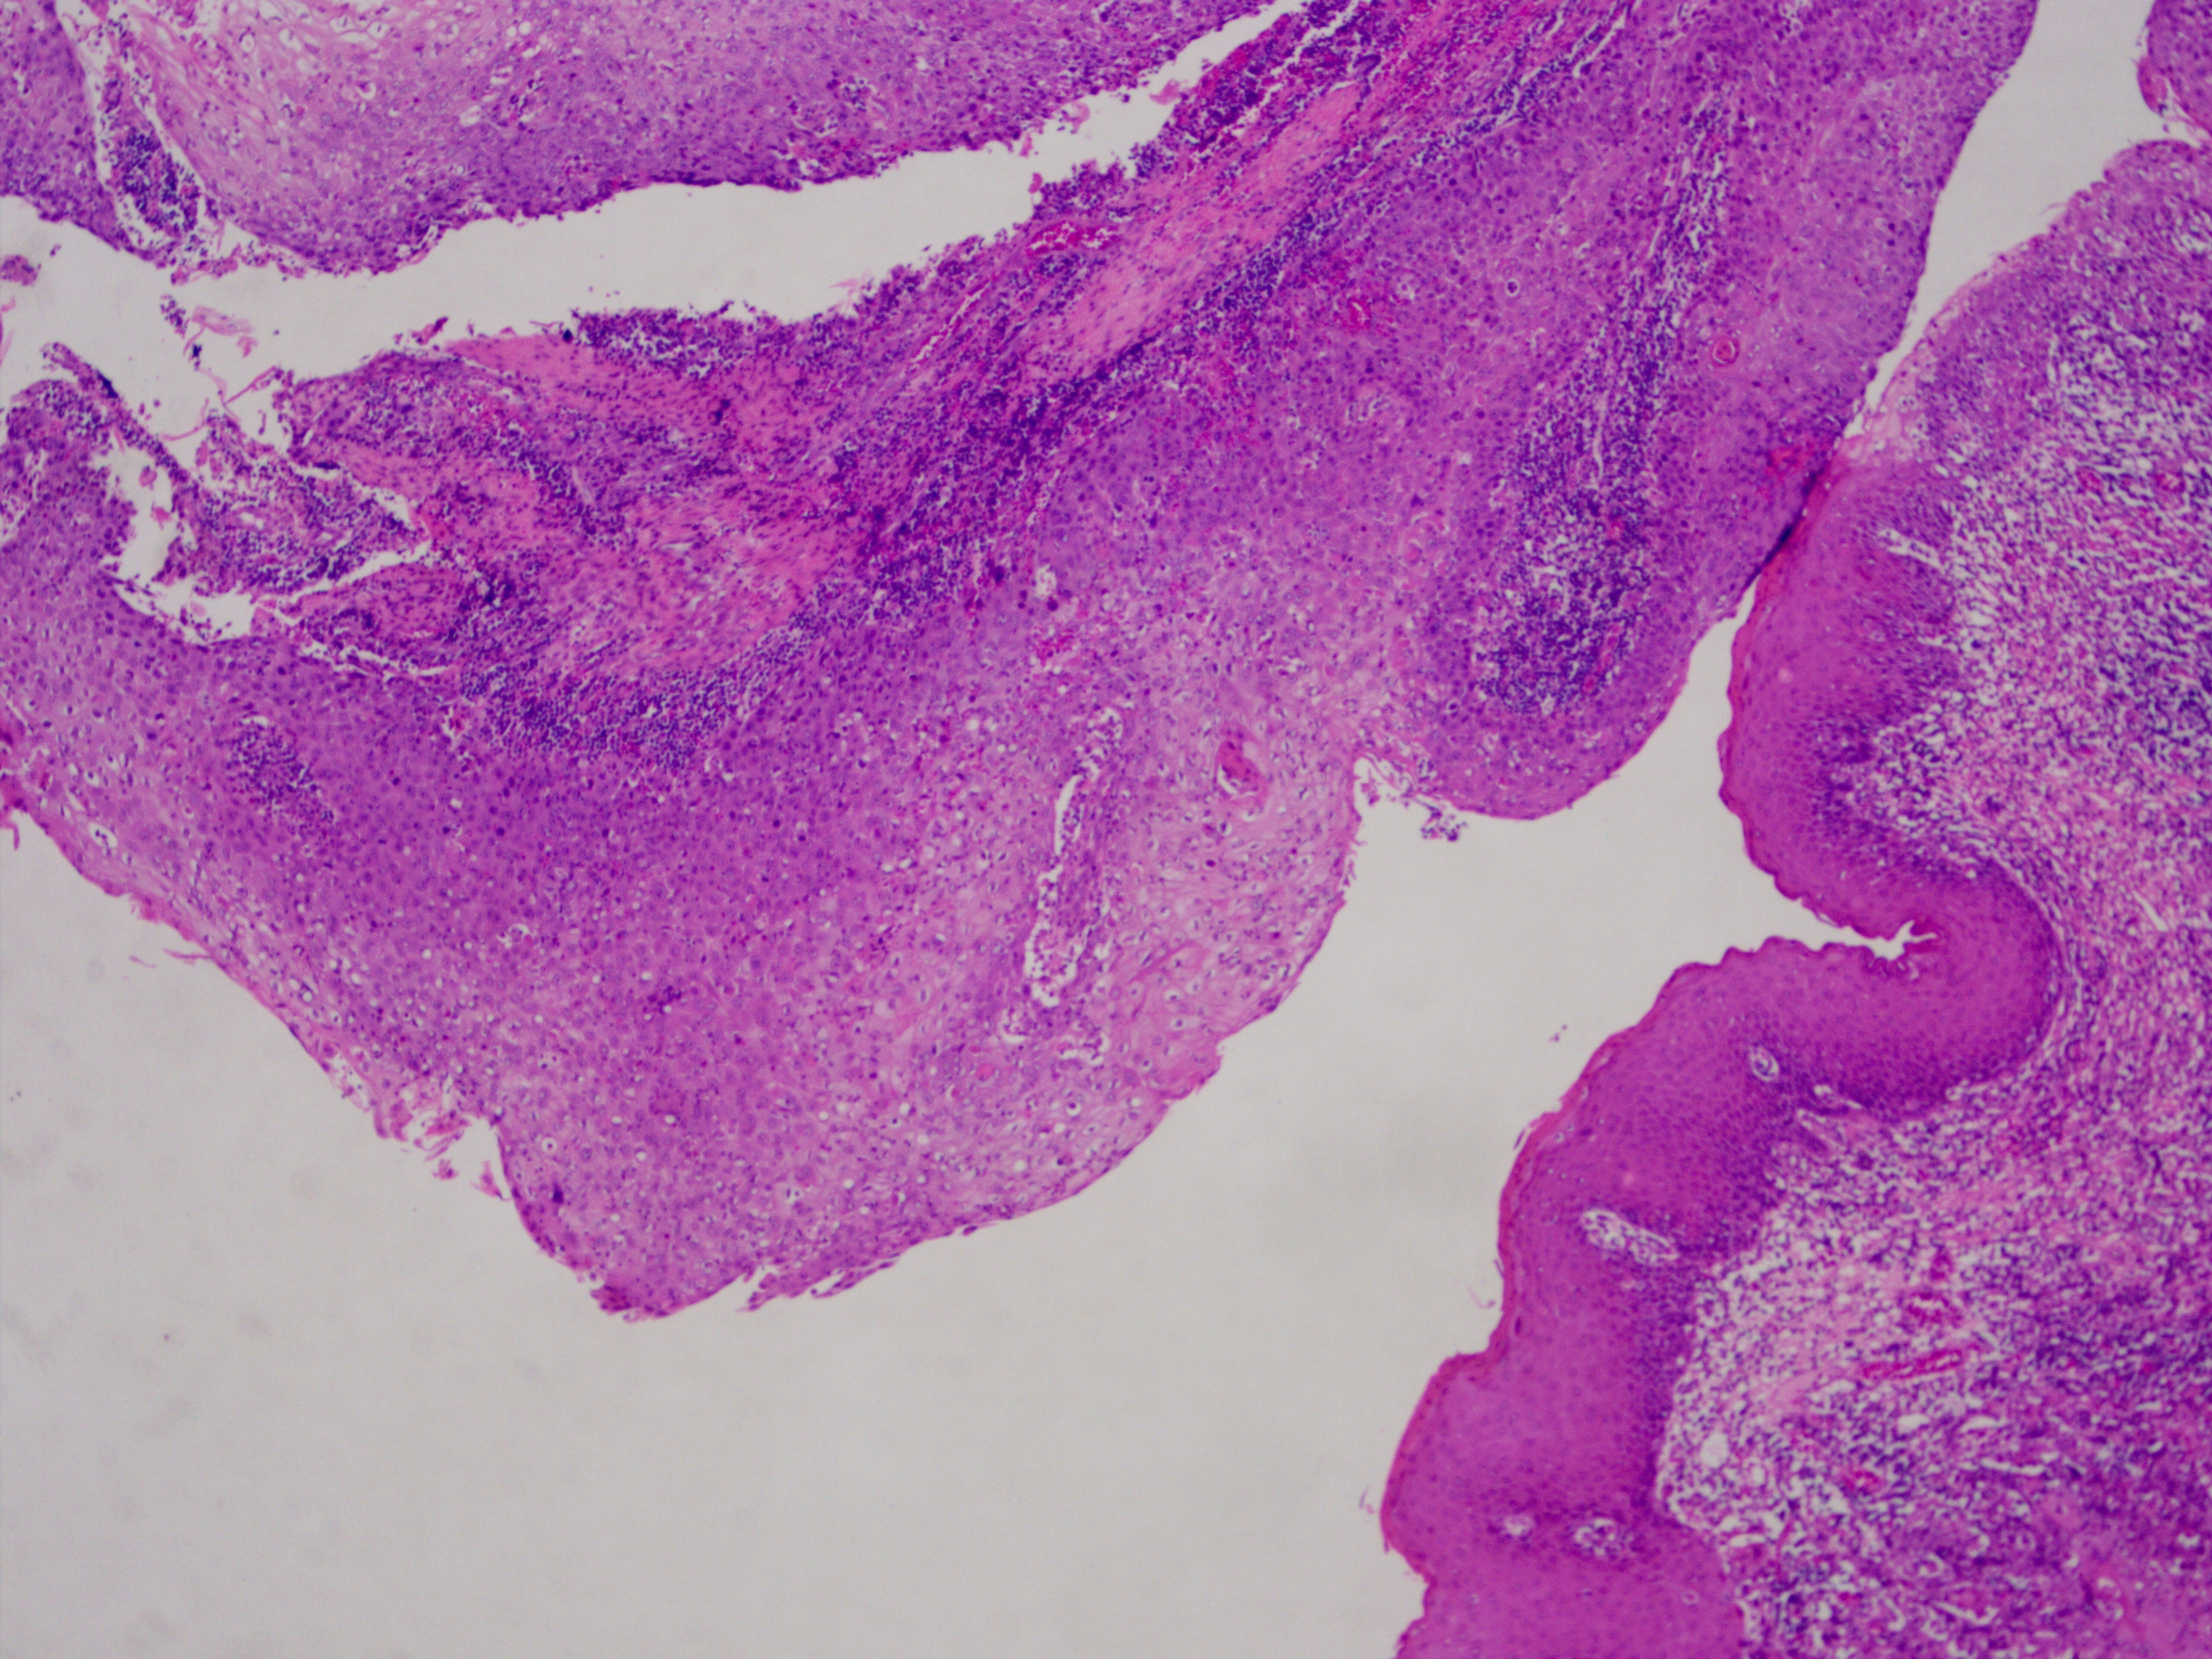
Figure 1. H&E, ×40.
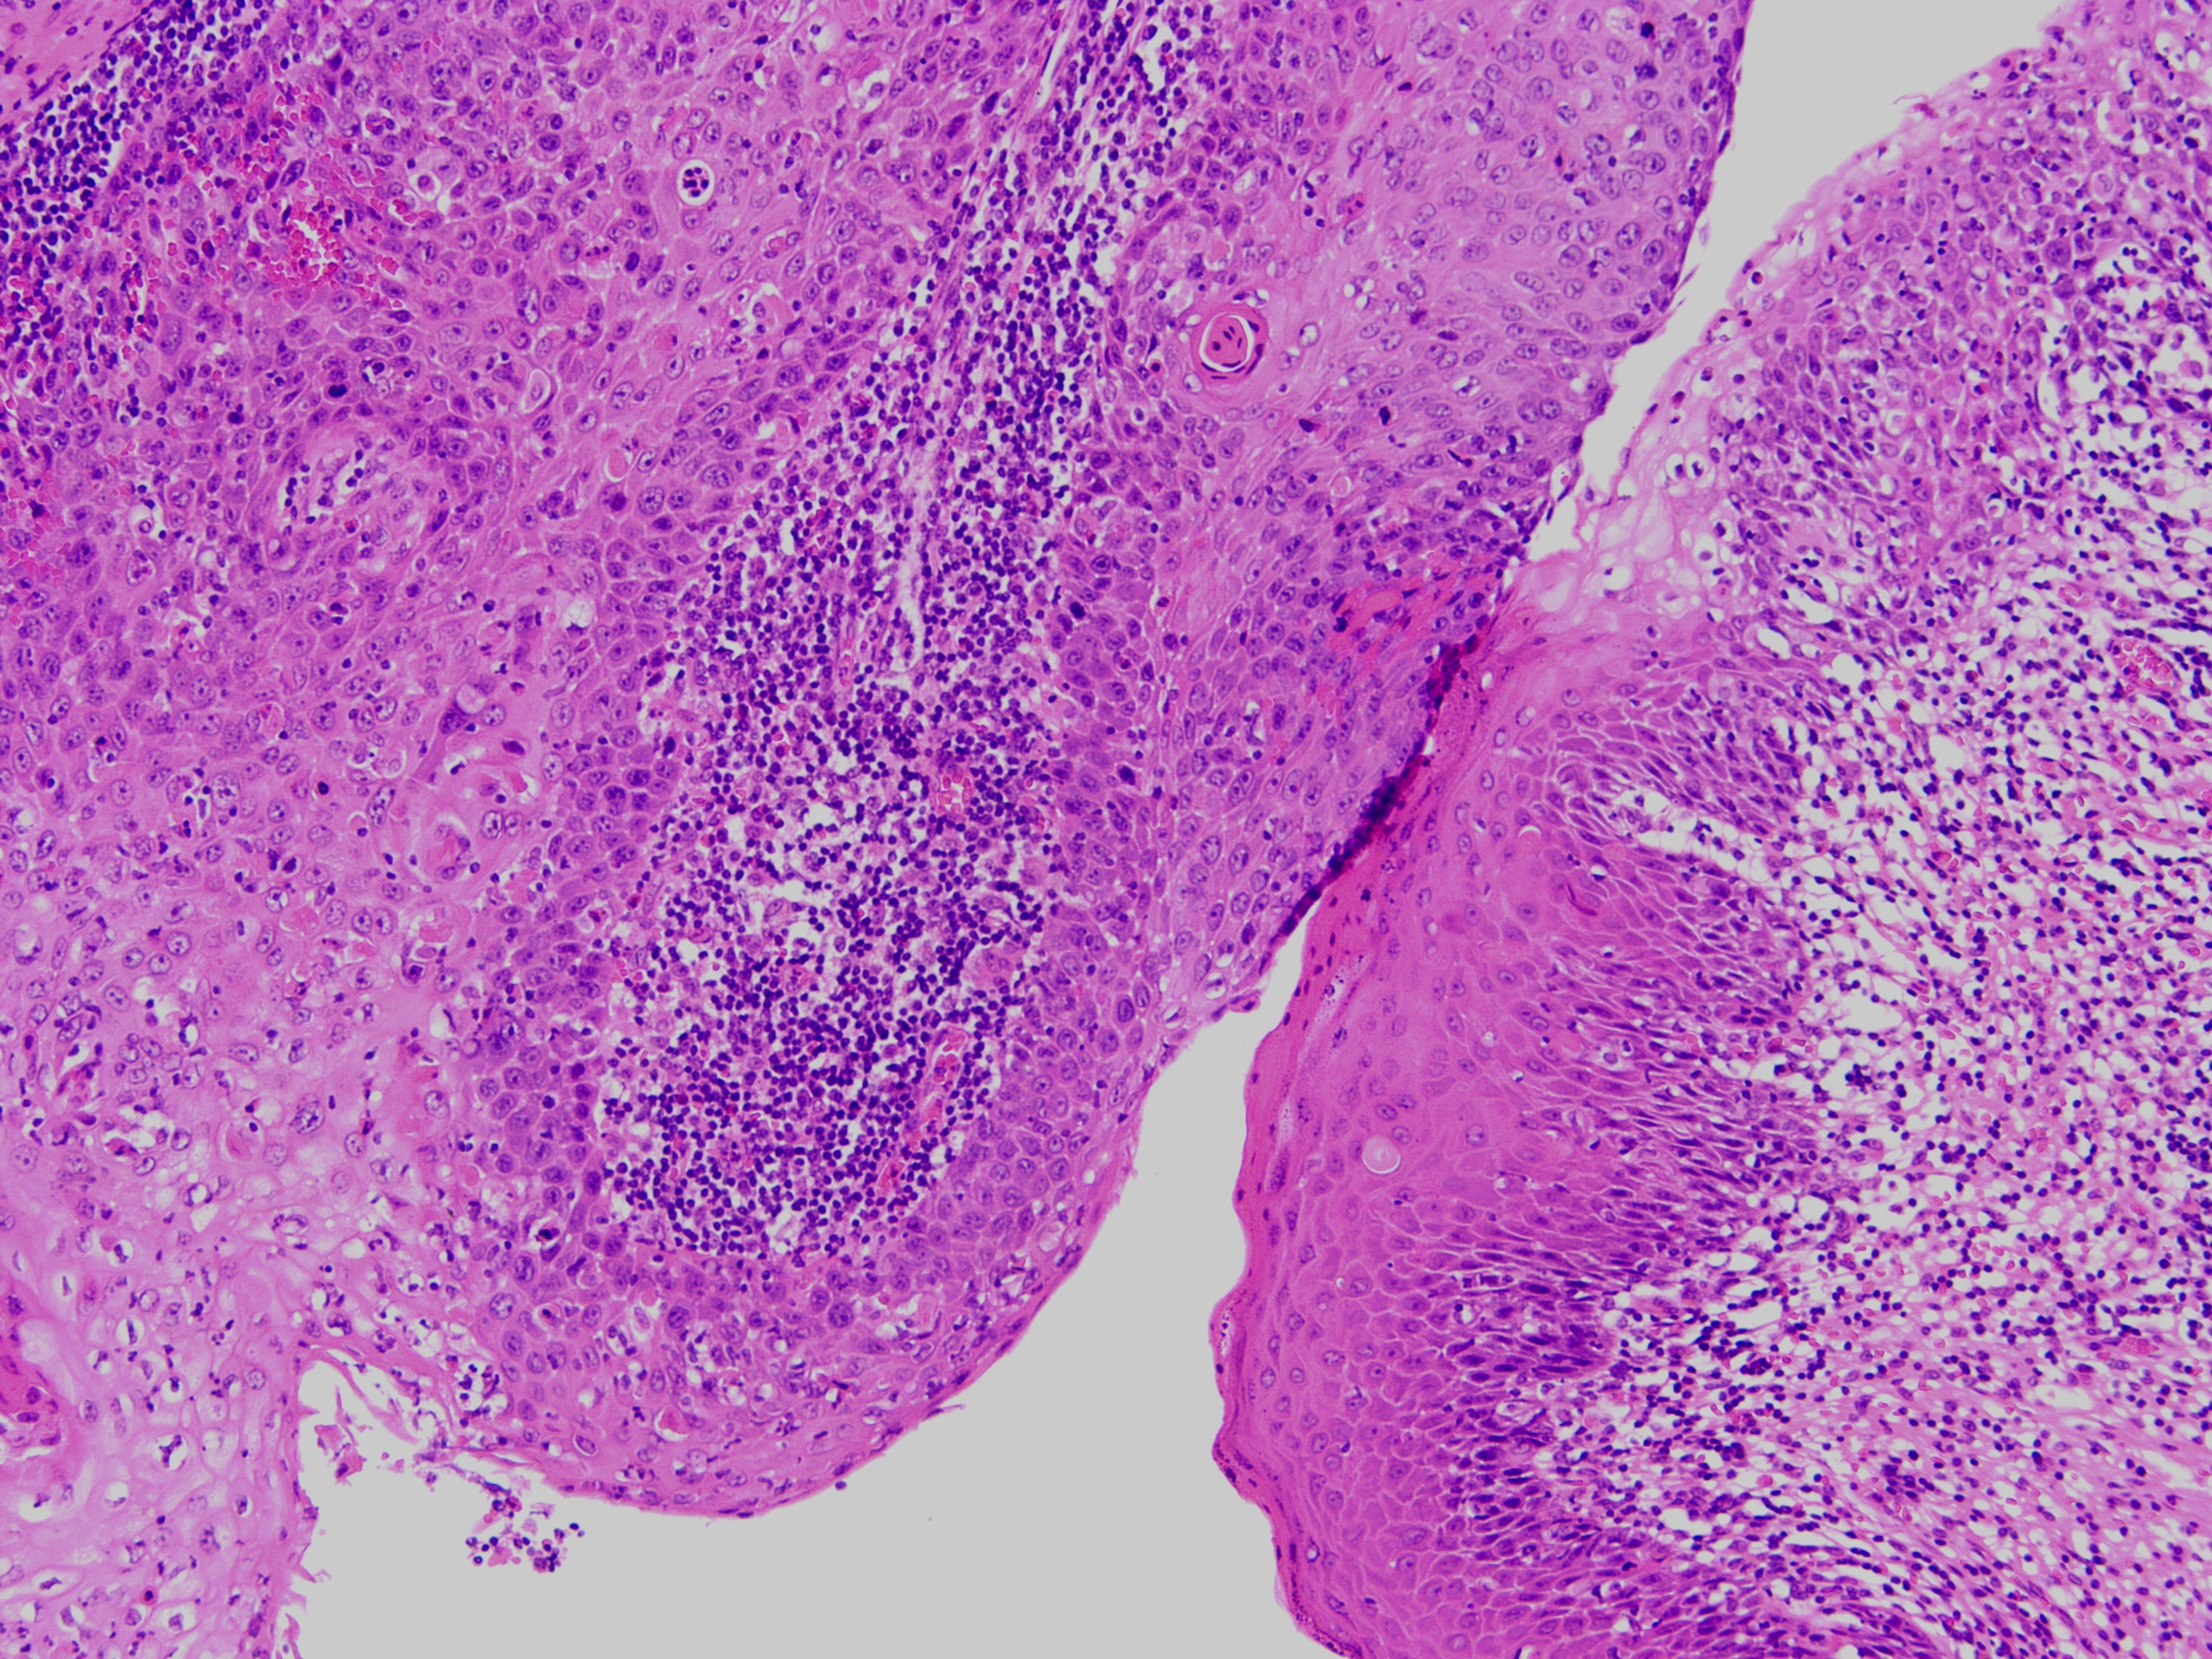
Figure 2. H&E, ×100.
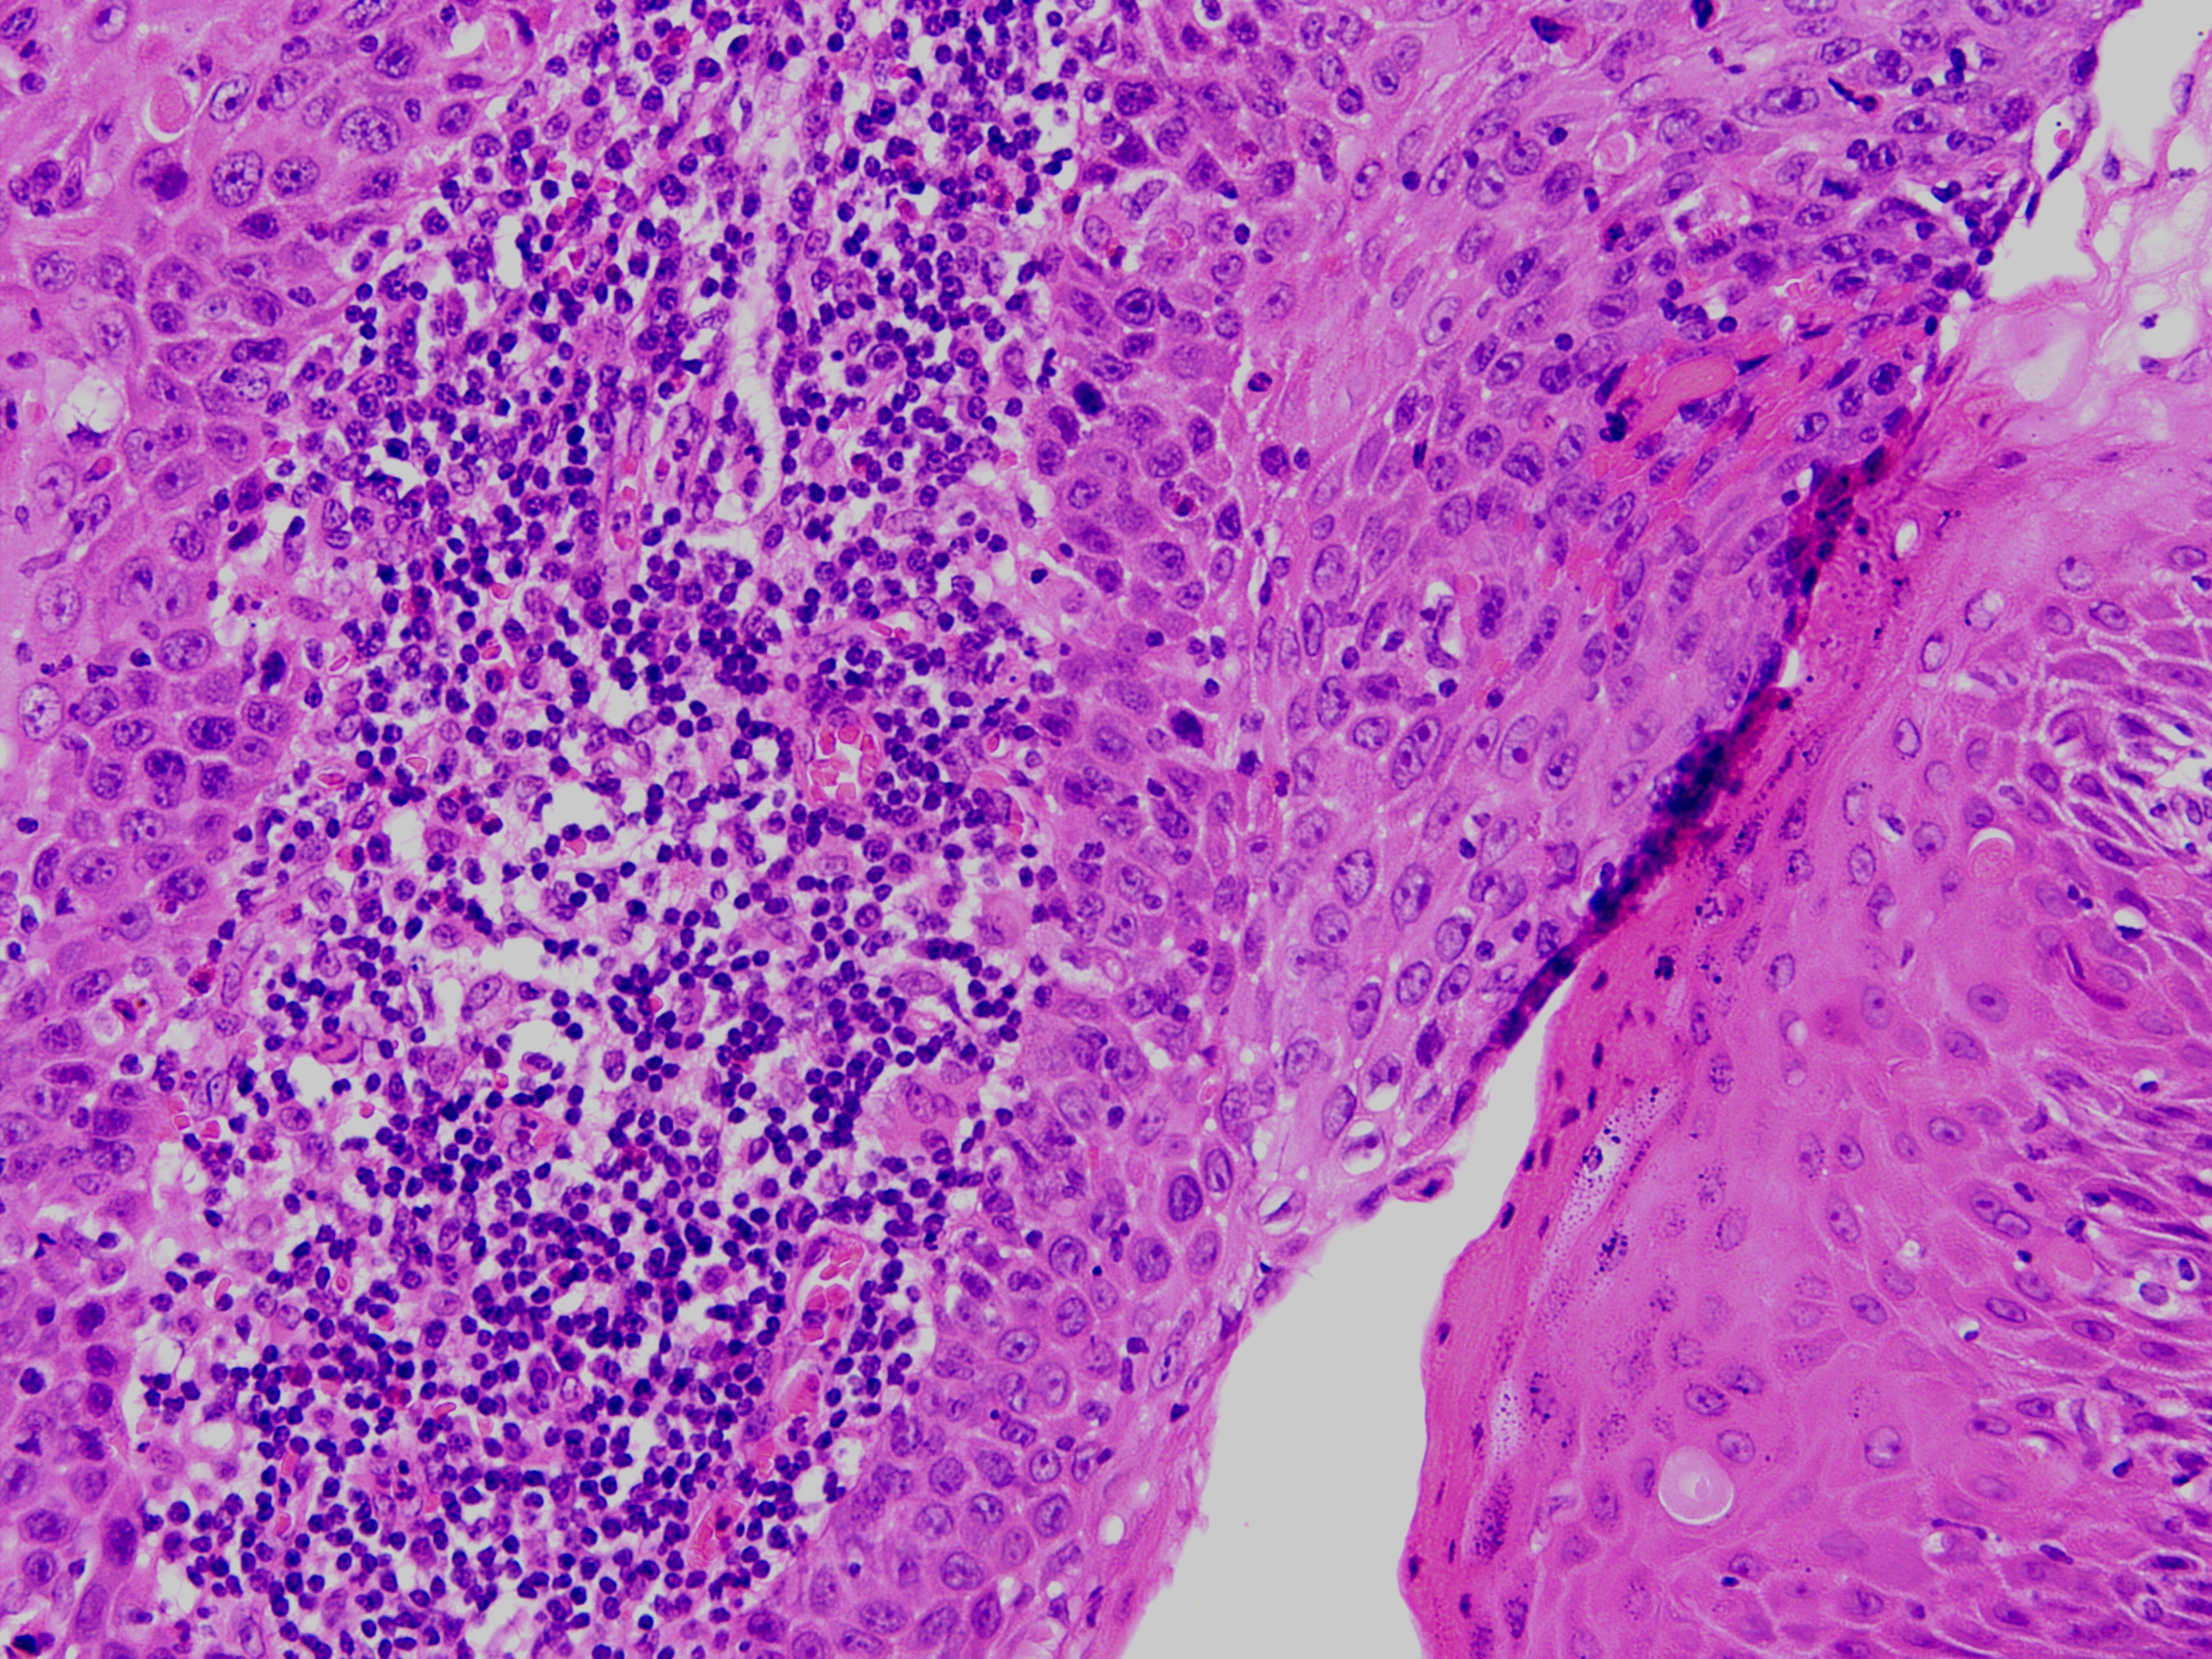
Figure 3. H&E, ×200.
H&E-stained tissue from a patient who had surgery for a lesion of the gingiva or jaw. The photos show the tumor.
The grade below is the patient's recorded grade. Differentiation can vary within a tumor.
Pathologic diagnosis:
Squamous cell carcinoma, moderately differentiated.